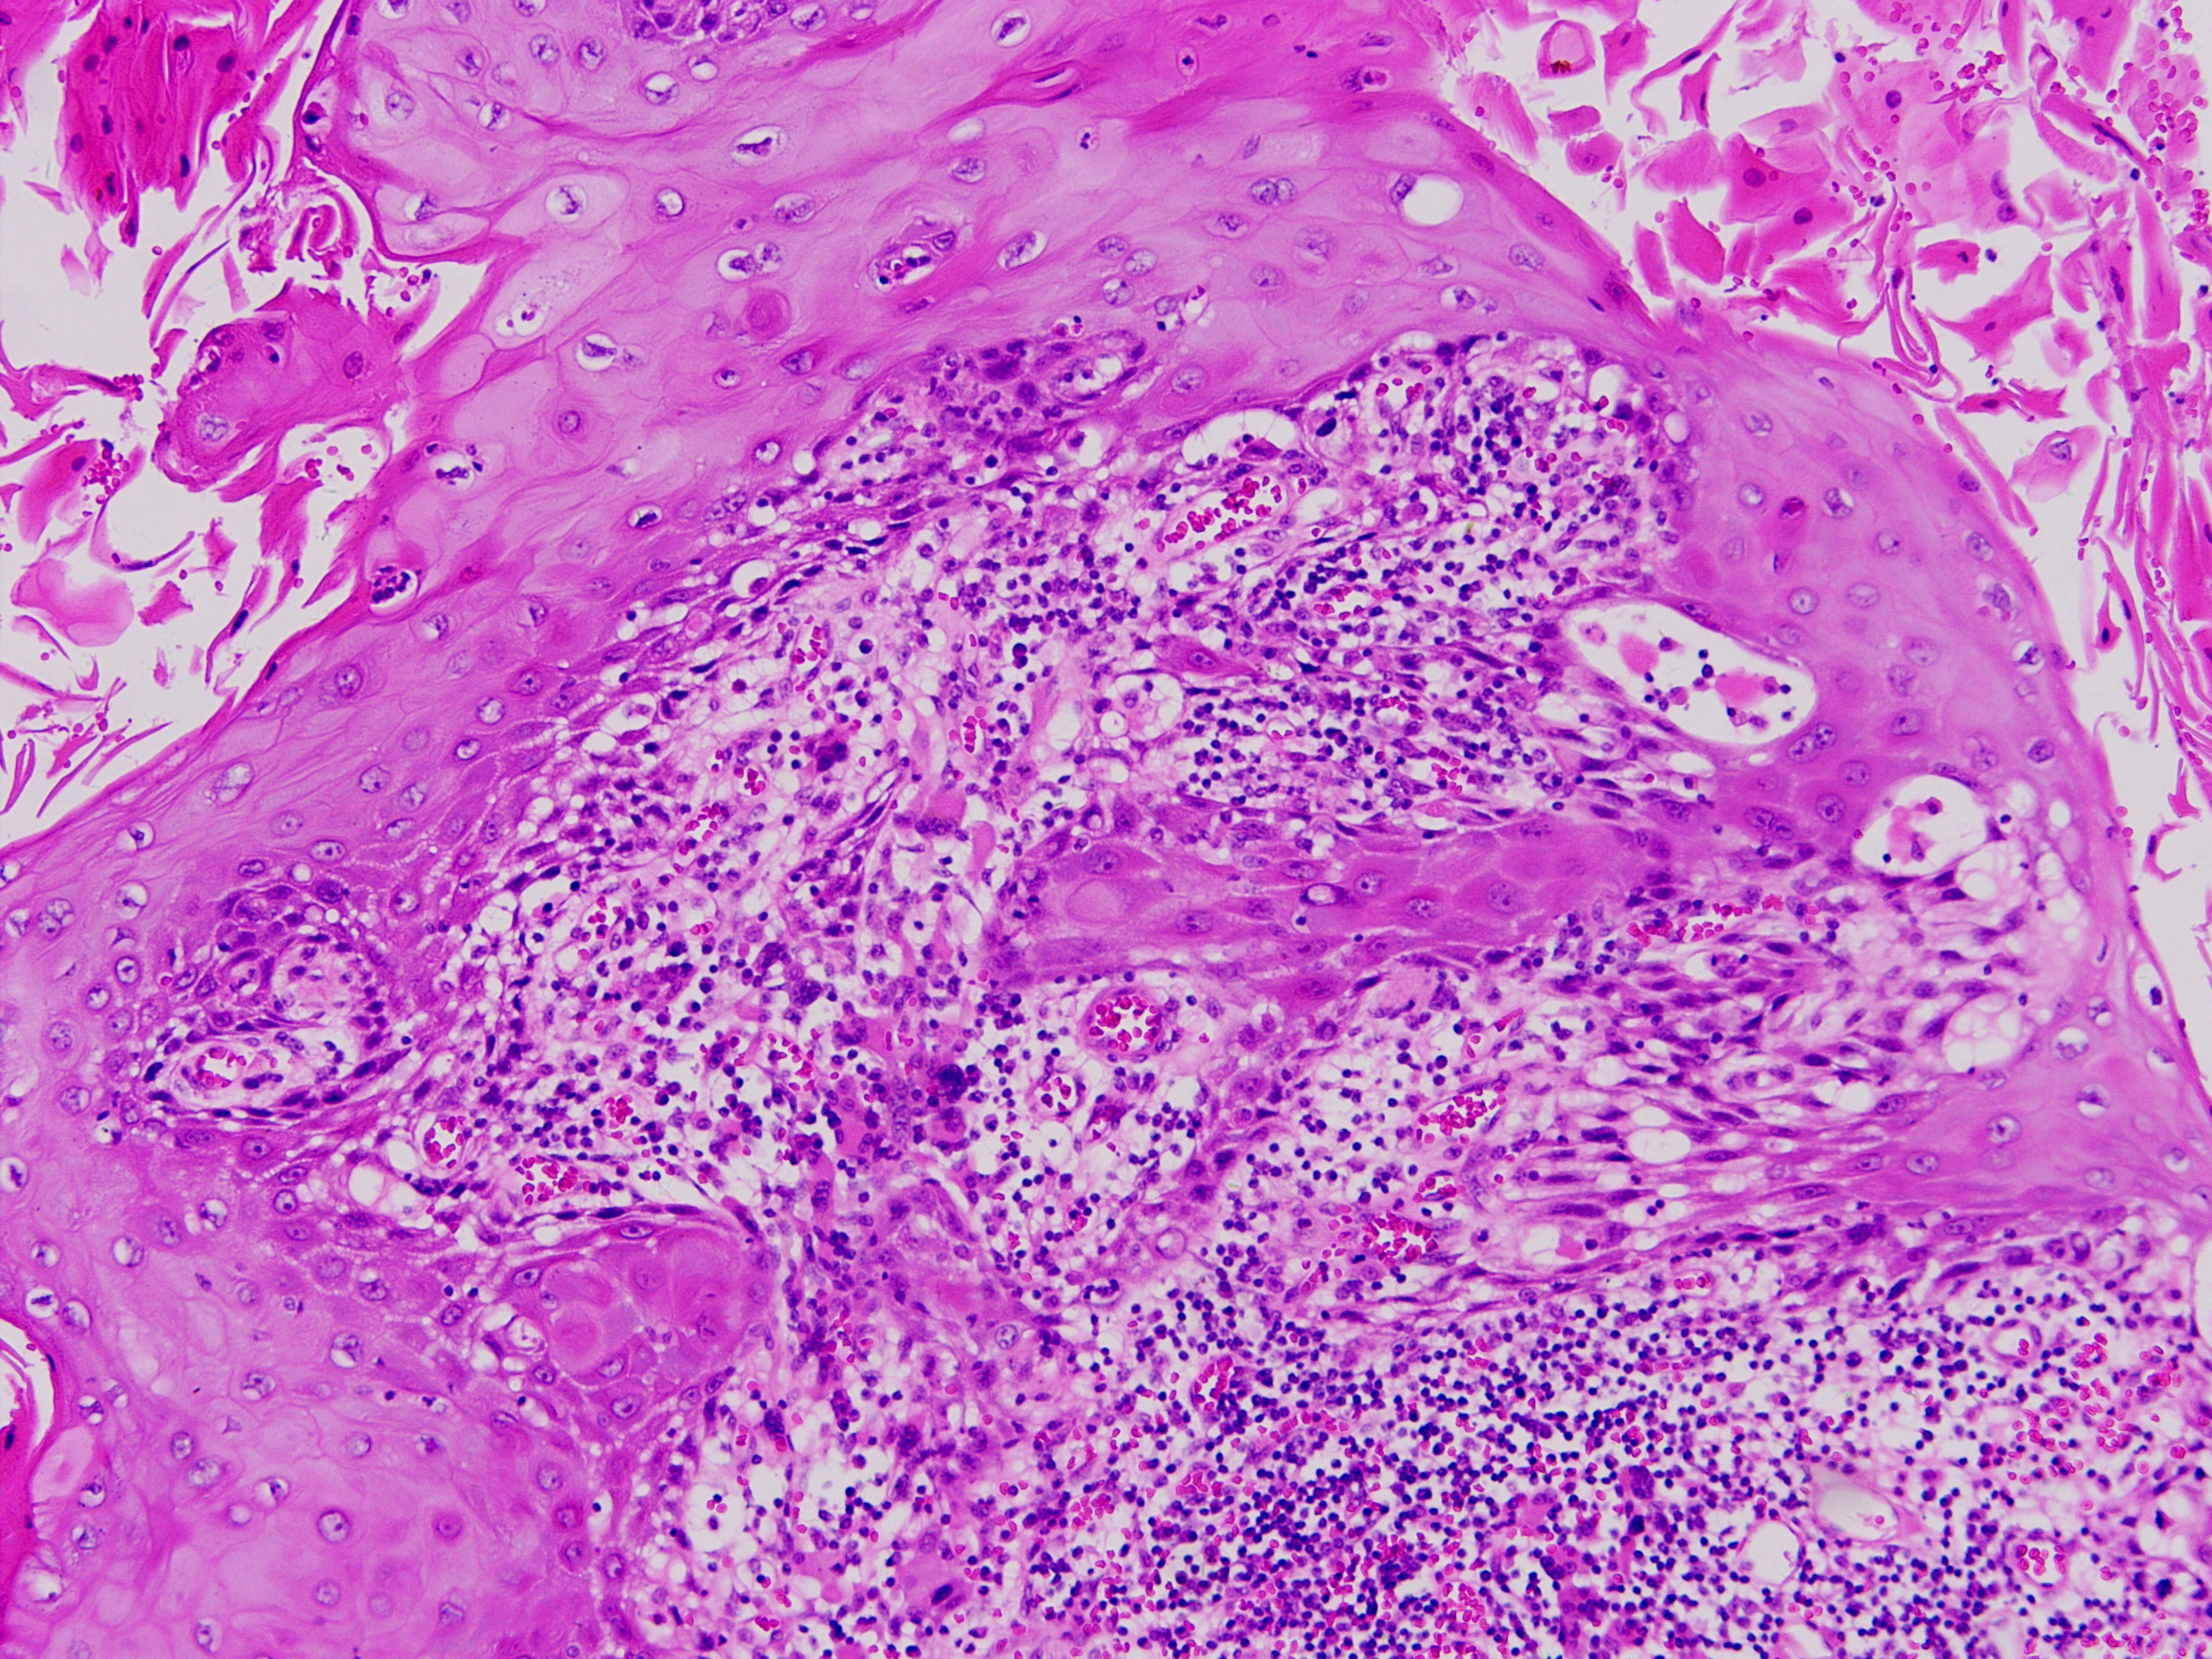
(H&E, total magnification 100×)
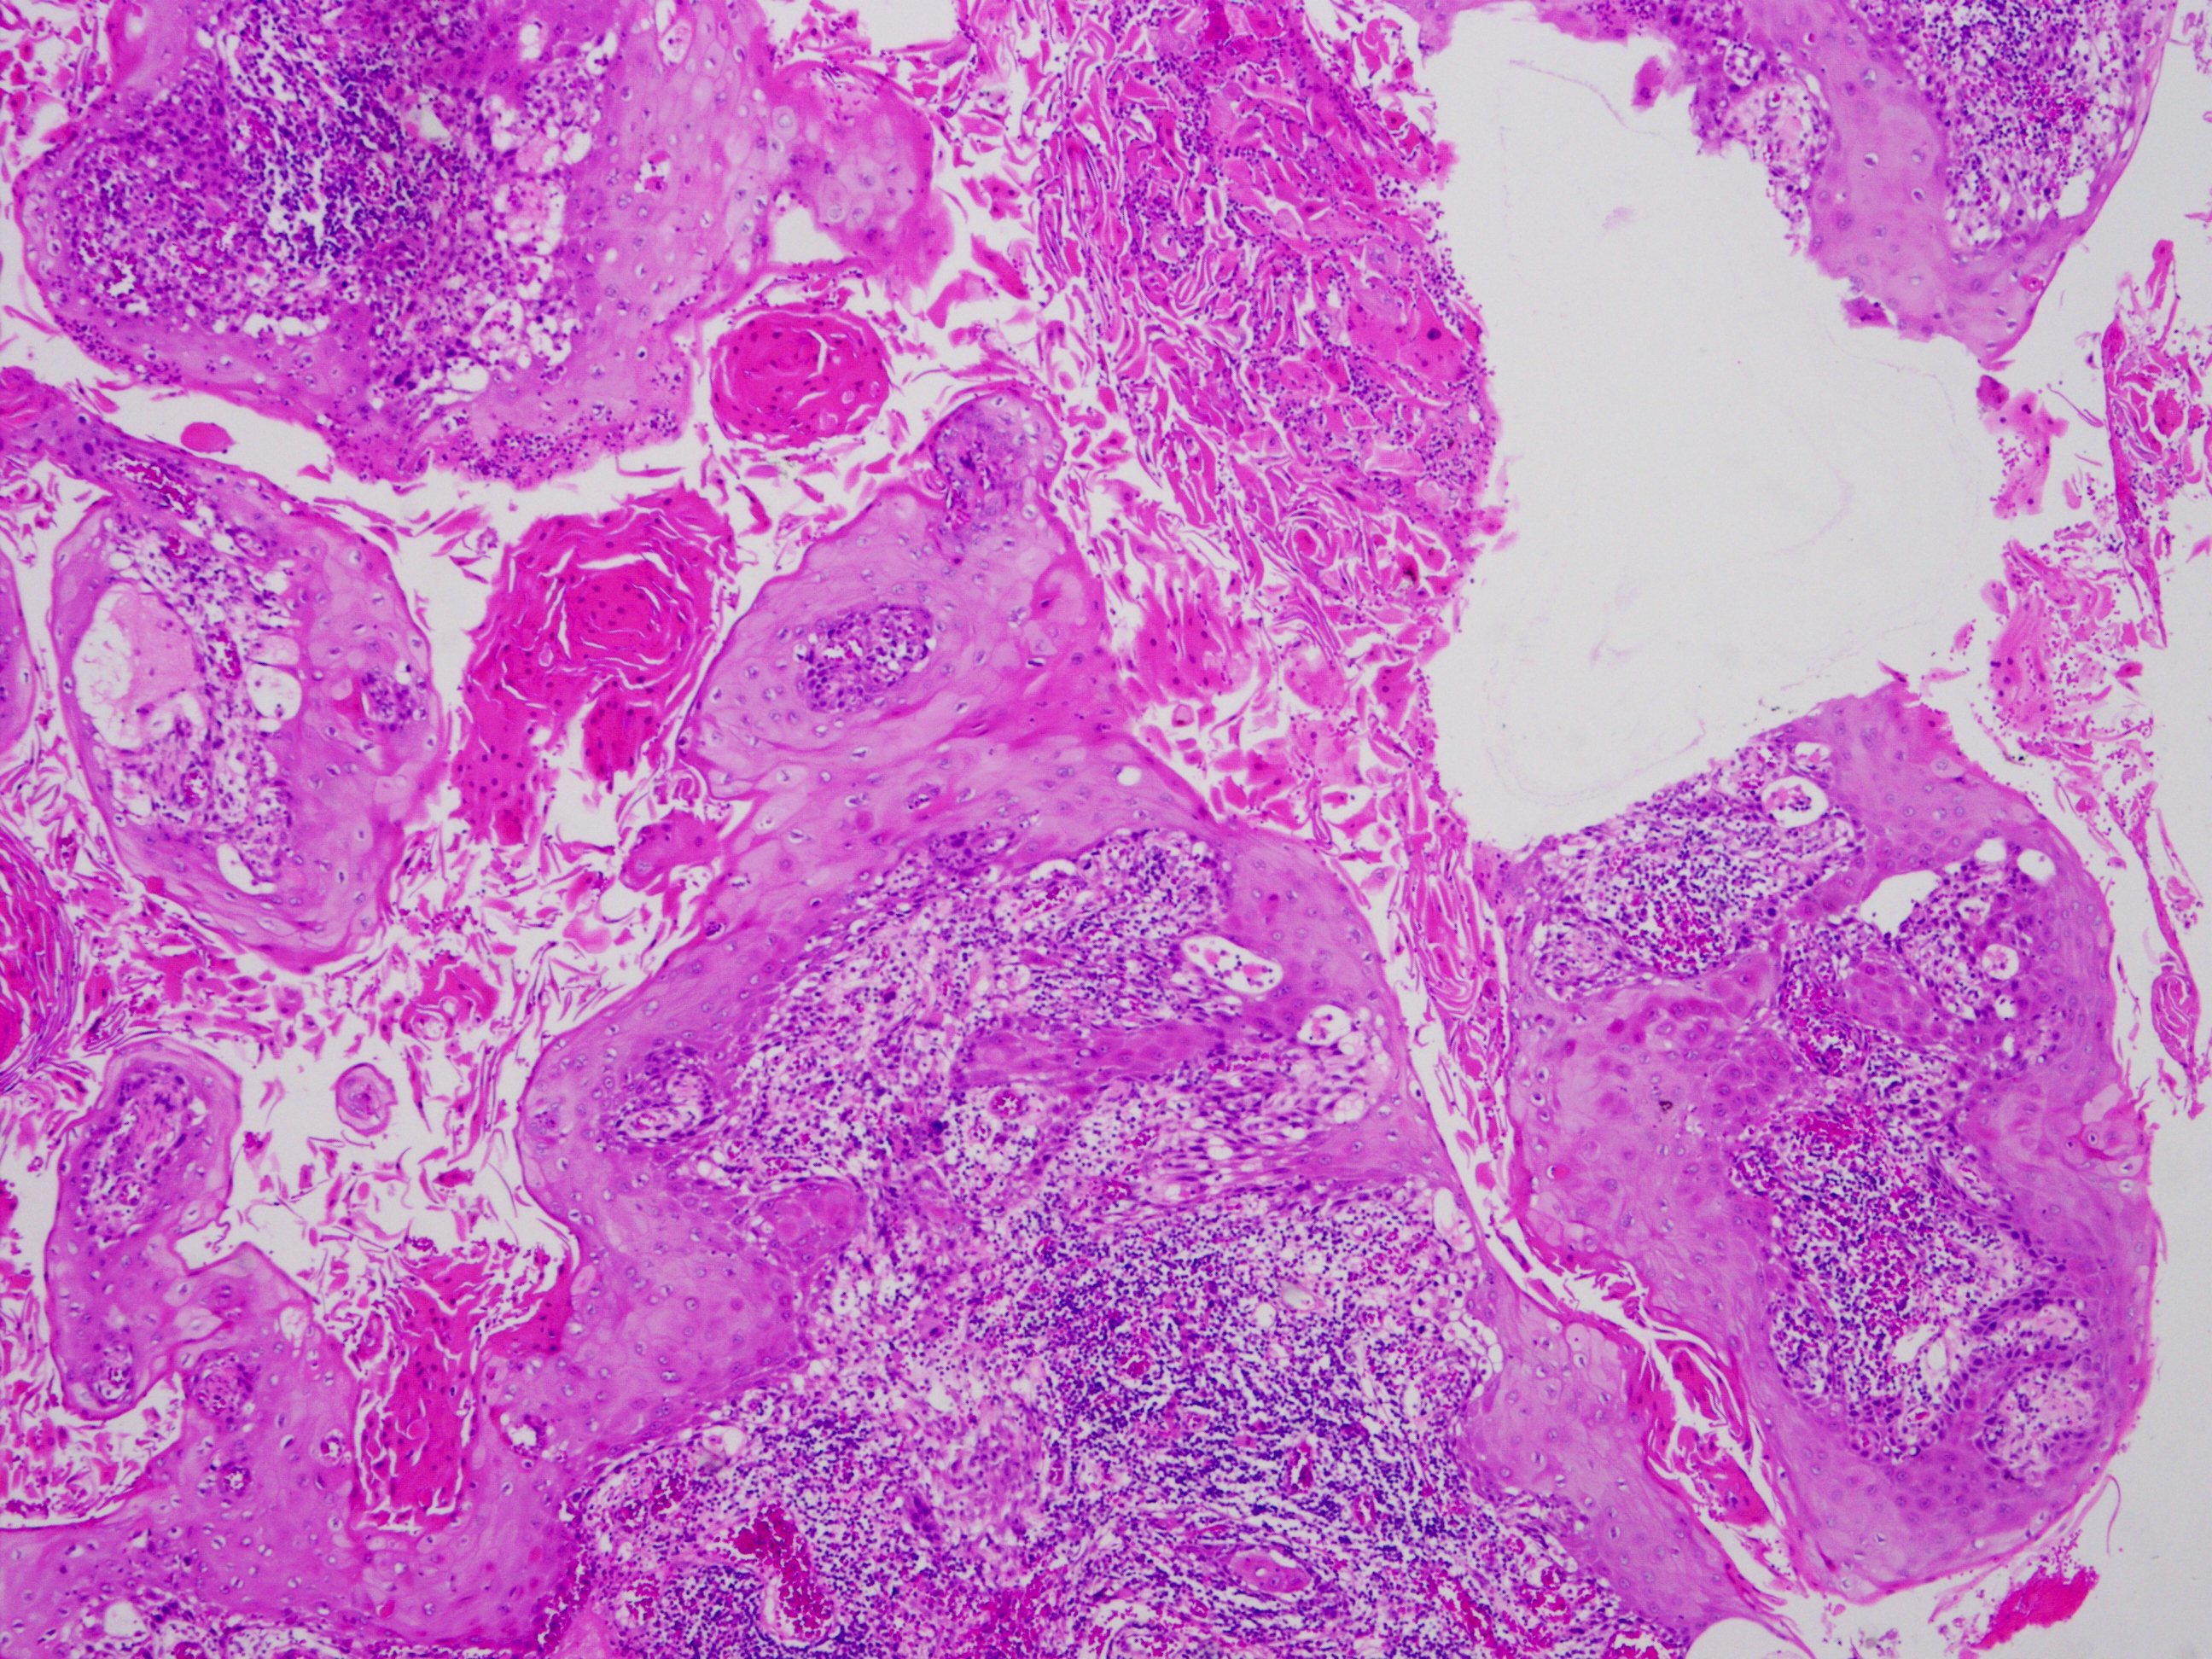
(H&E, total magnification 40×)
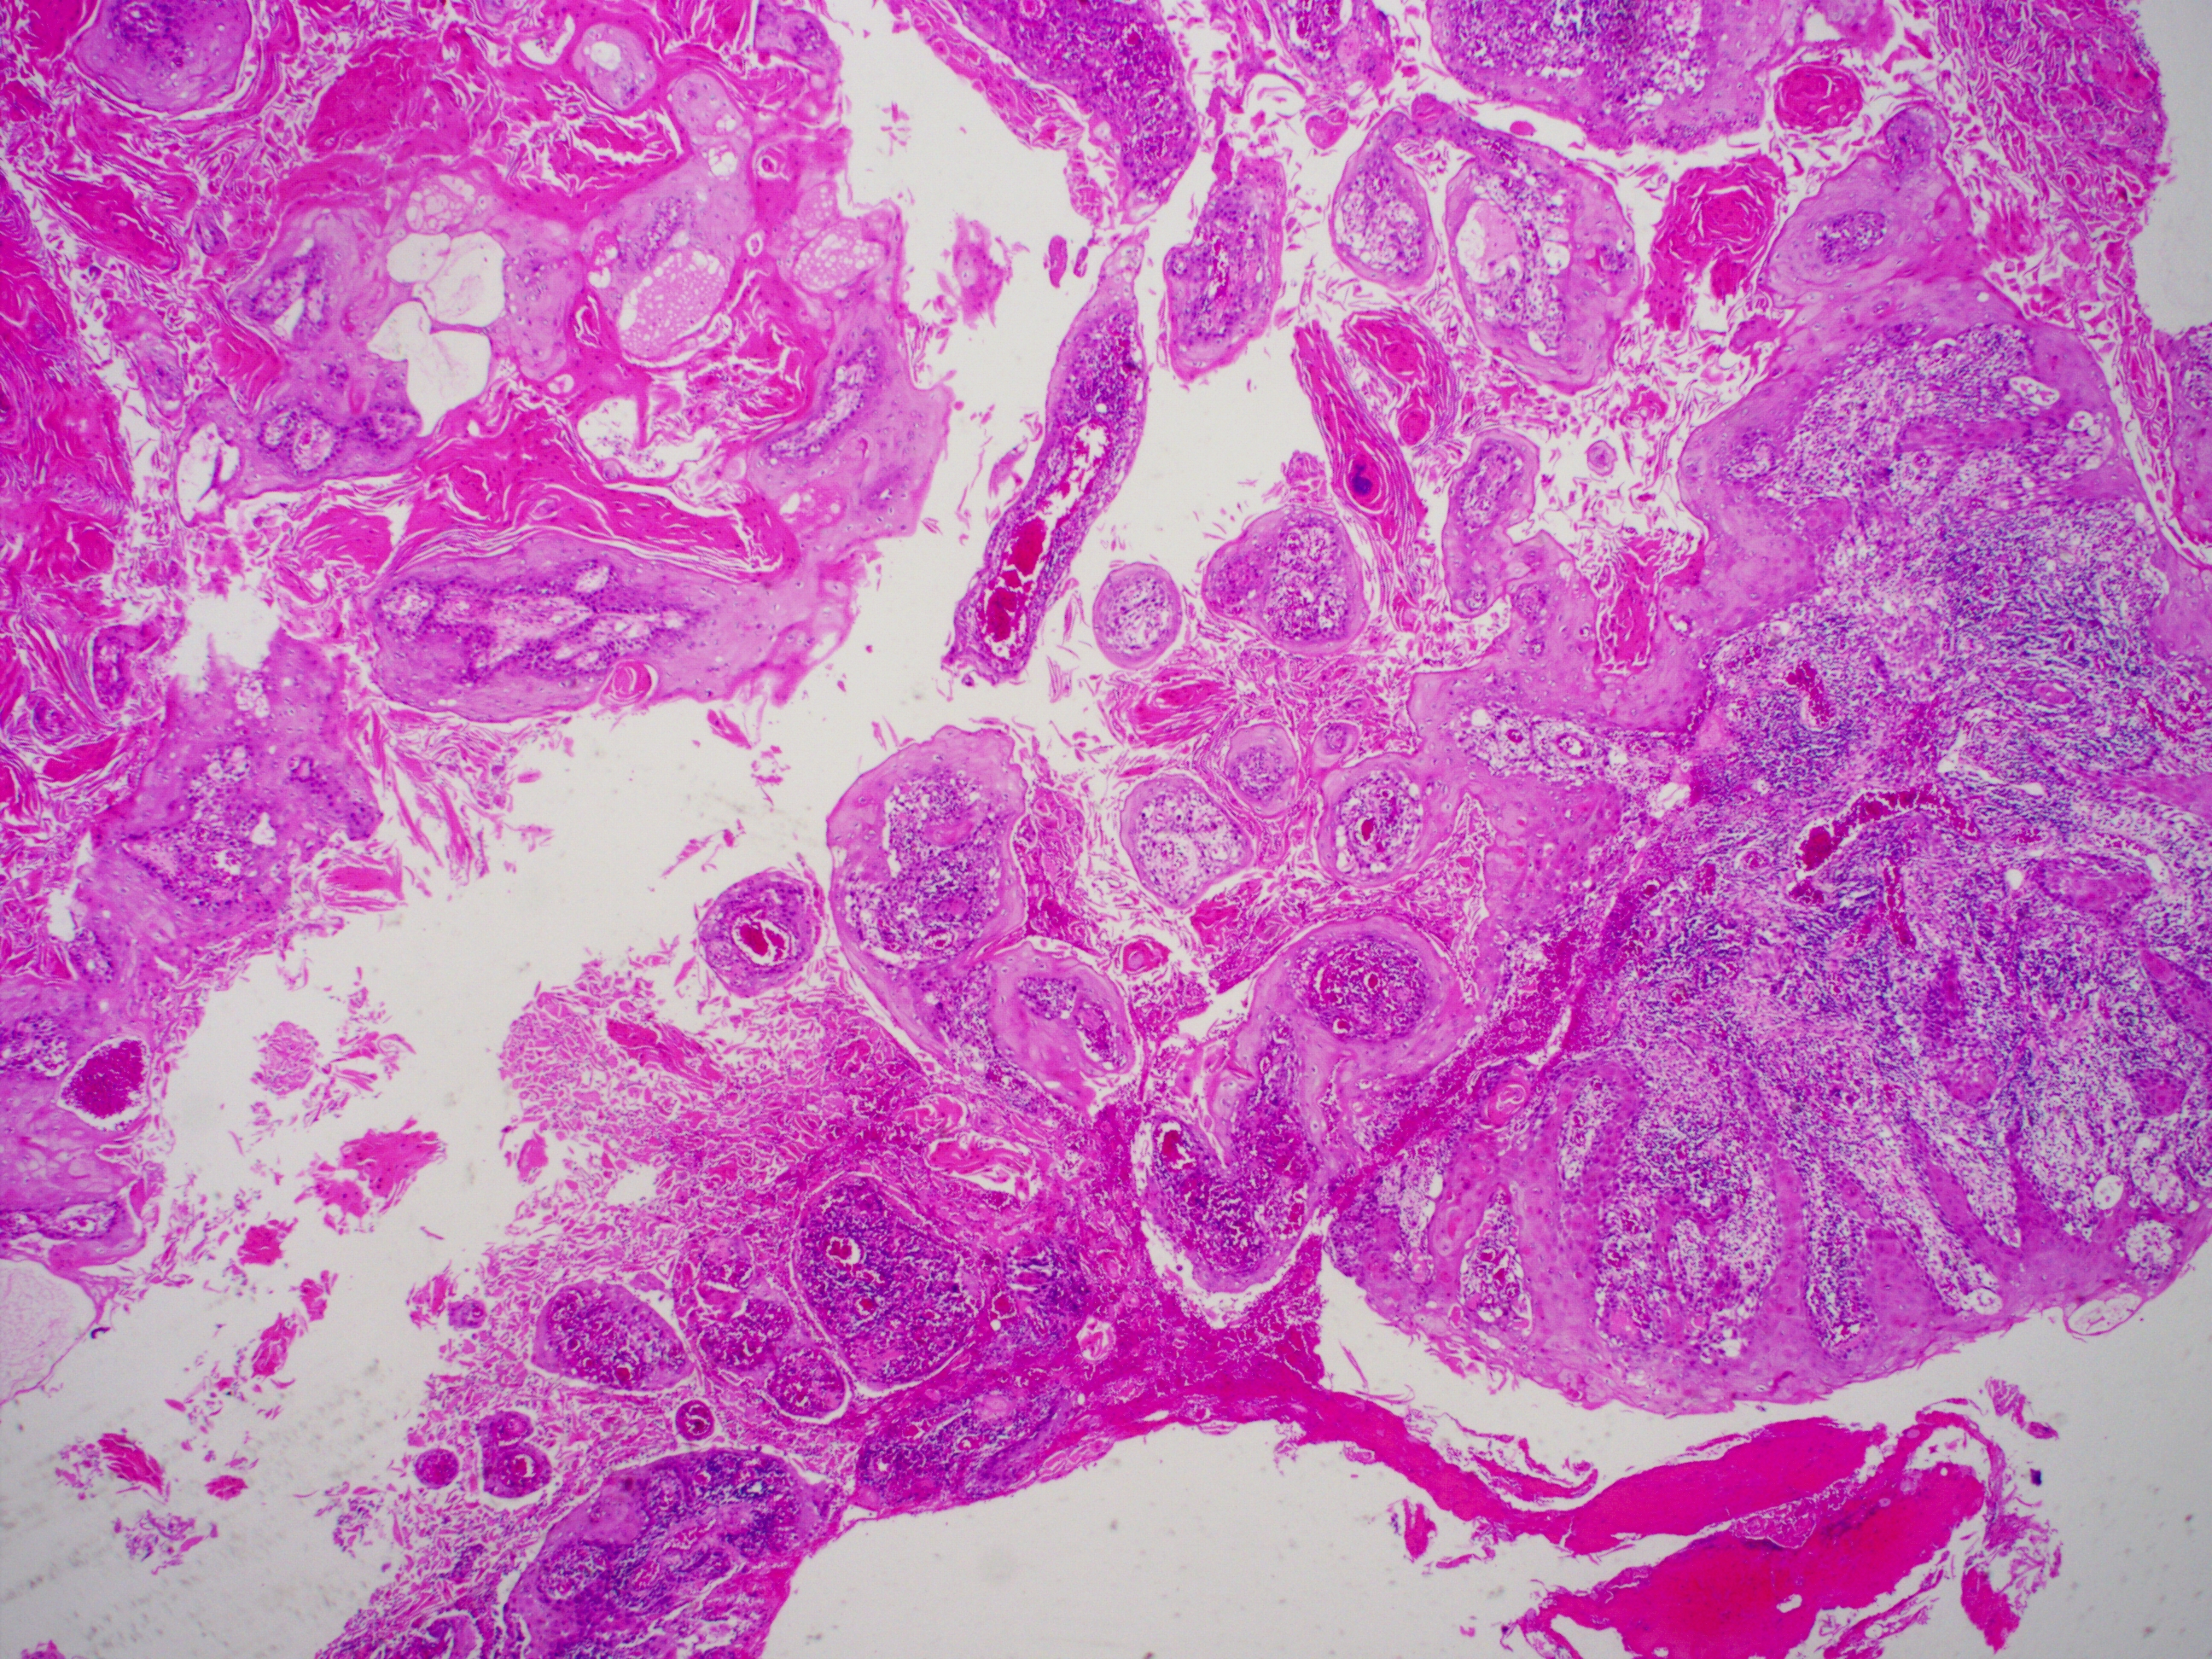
(H&E, total magnification 20×)
Three views of one area: a lesion removed from the inner cheek, stained with H&E, showing the central part of the tumor.
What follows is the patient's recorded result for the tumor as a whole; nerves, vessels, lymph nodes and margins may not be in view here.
The diagnosis is moderately differentiated oral squamous cell carcinoma. The patient's record lists regional lymph node metastasis. The record does not list vascular invasion or perineural invasion. The surgical margin was negative.